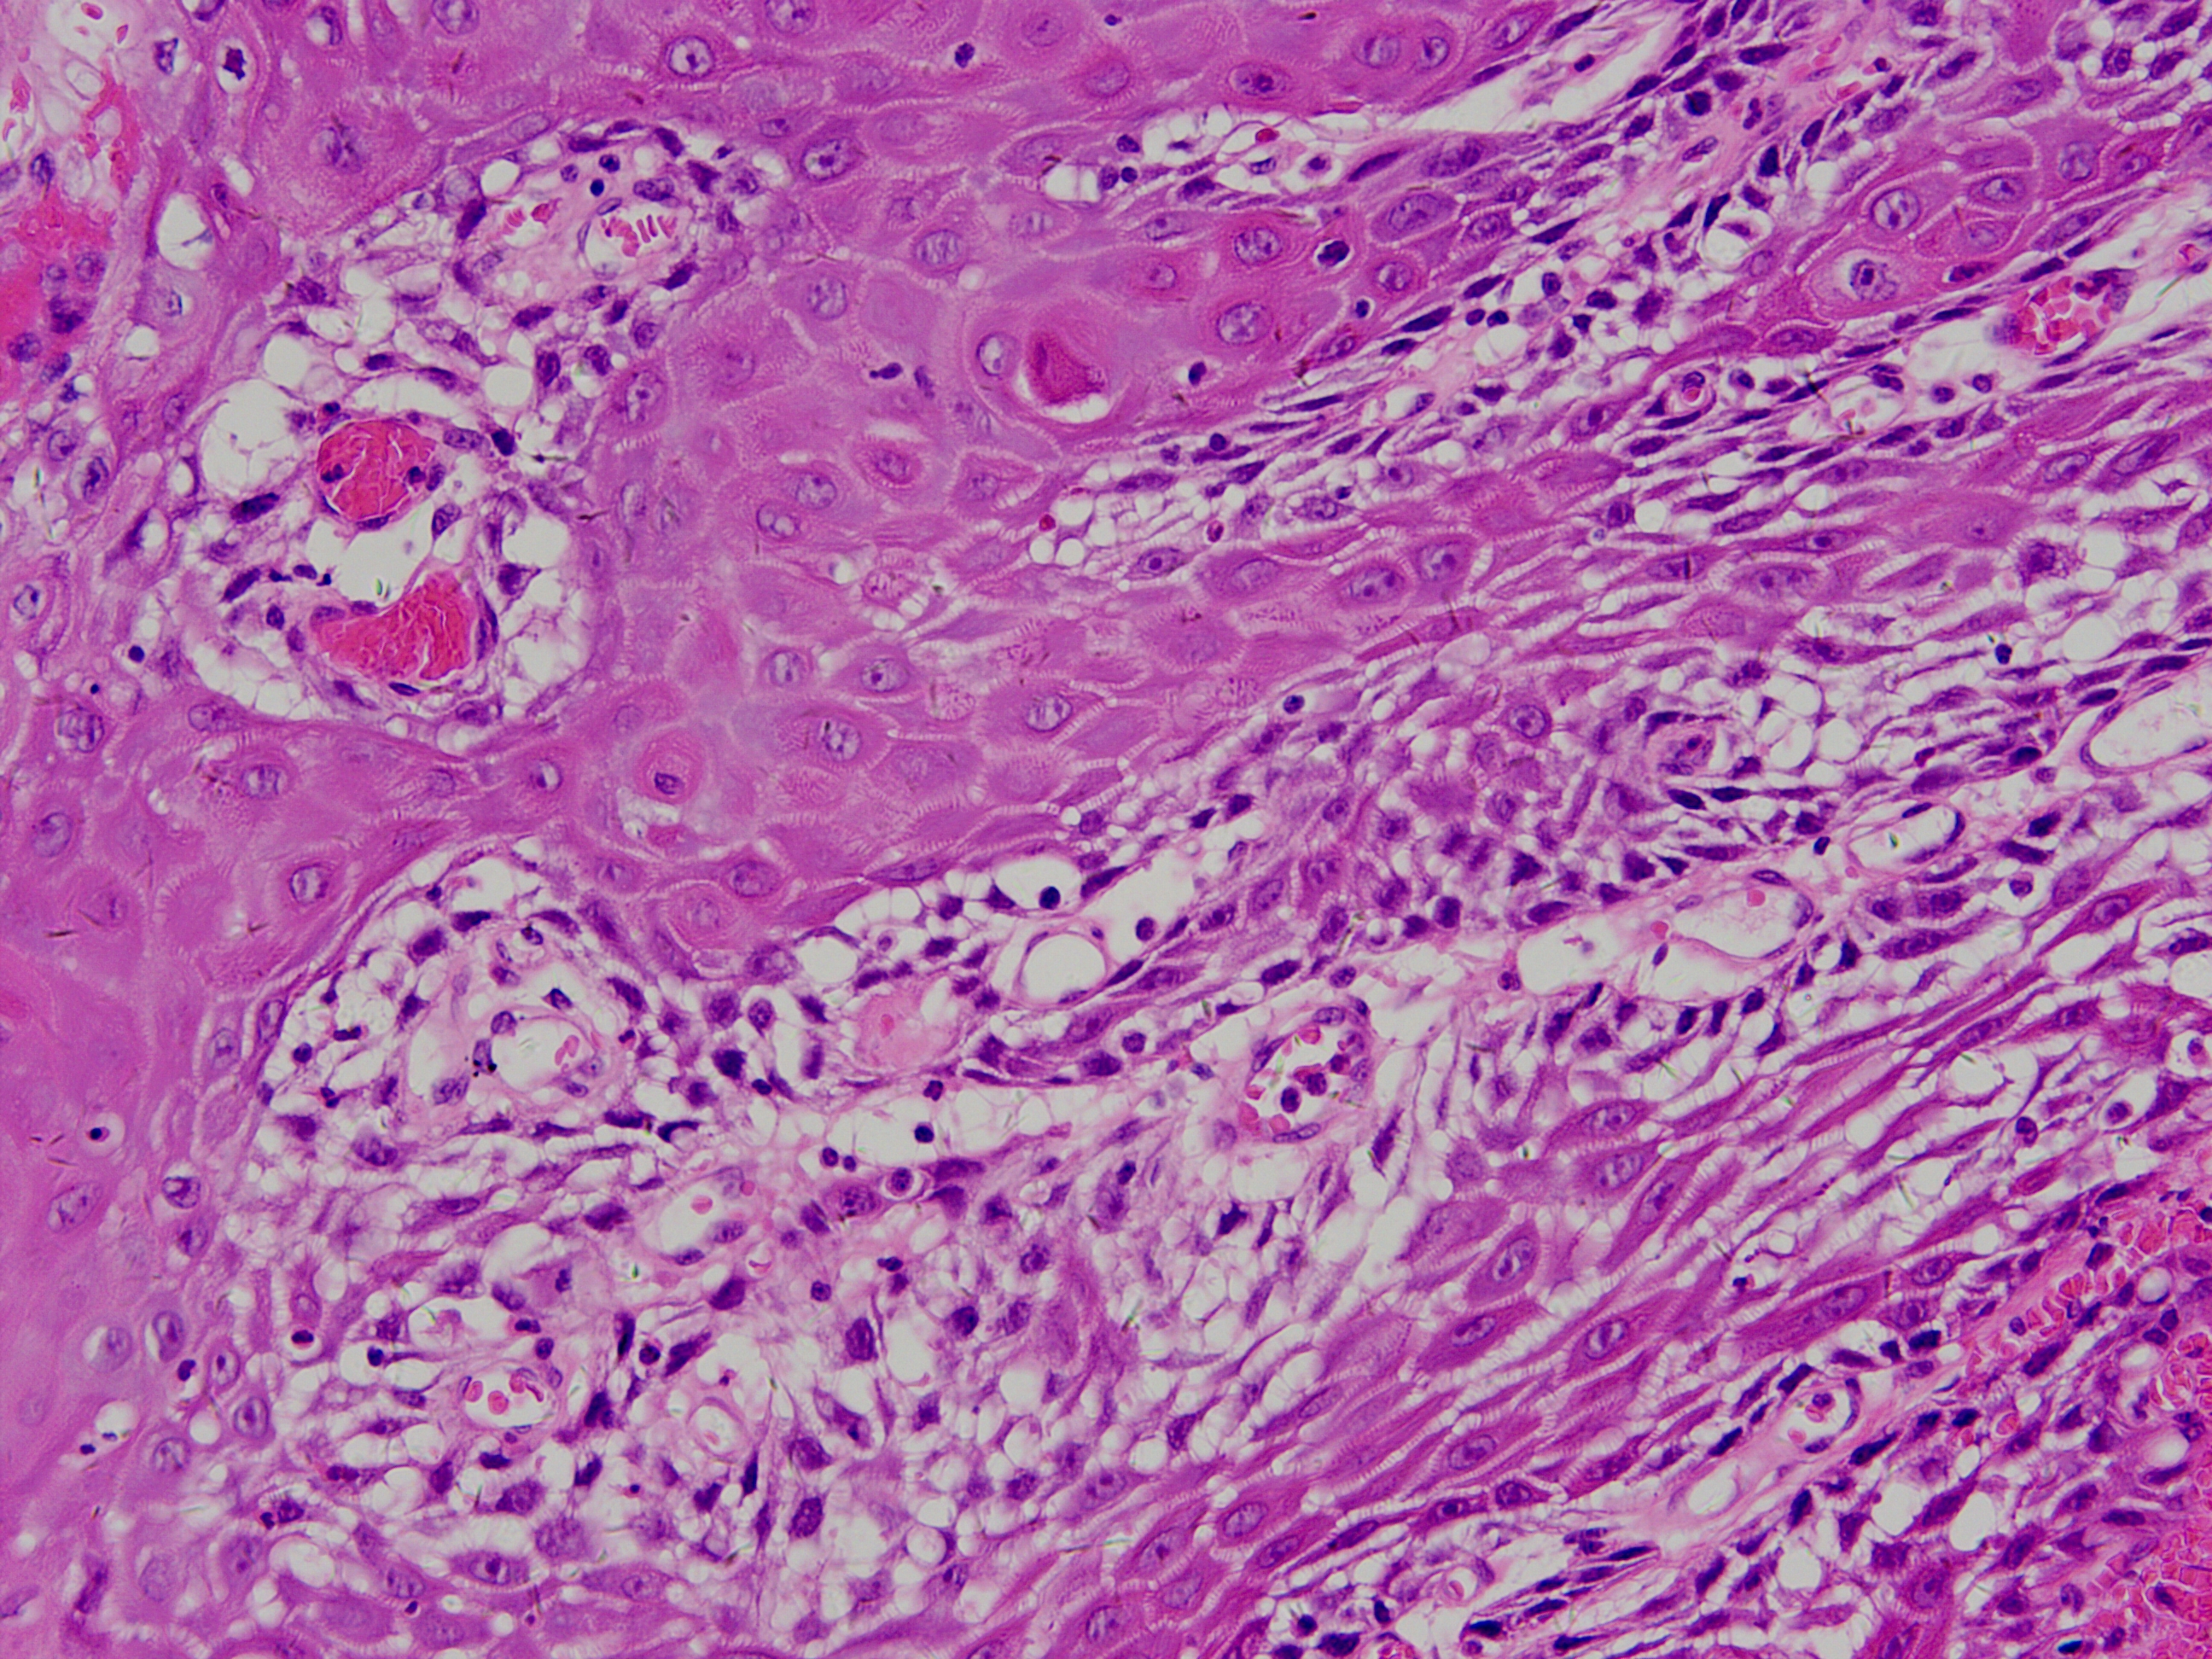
Figure 1. H&E, original magnification ×200.
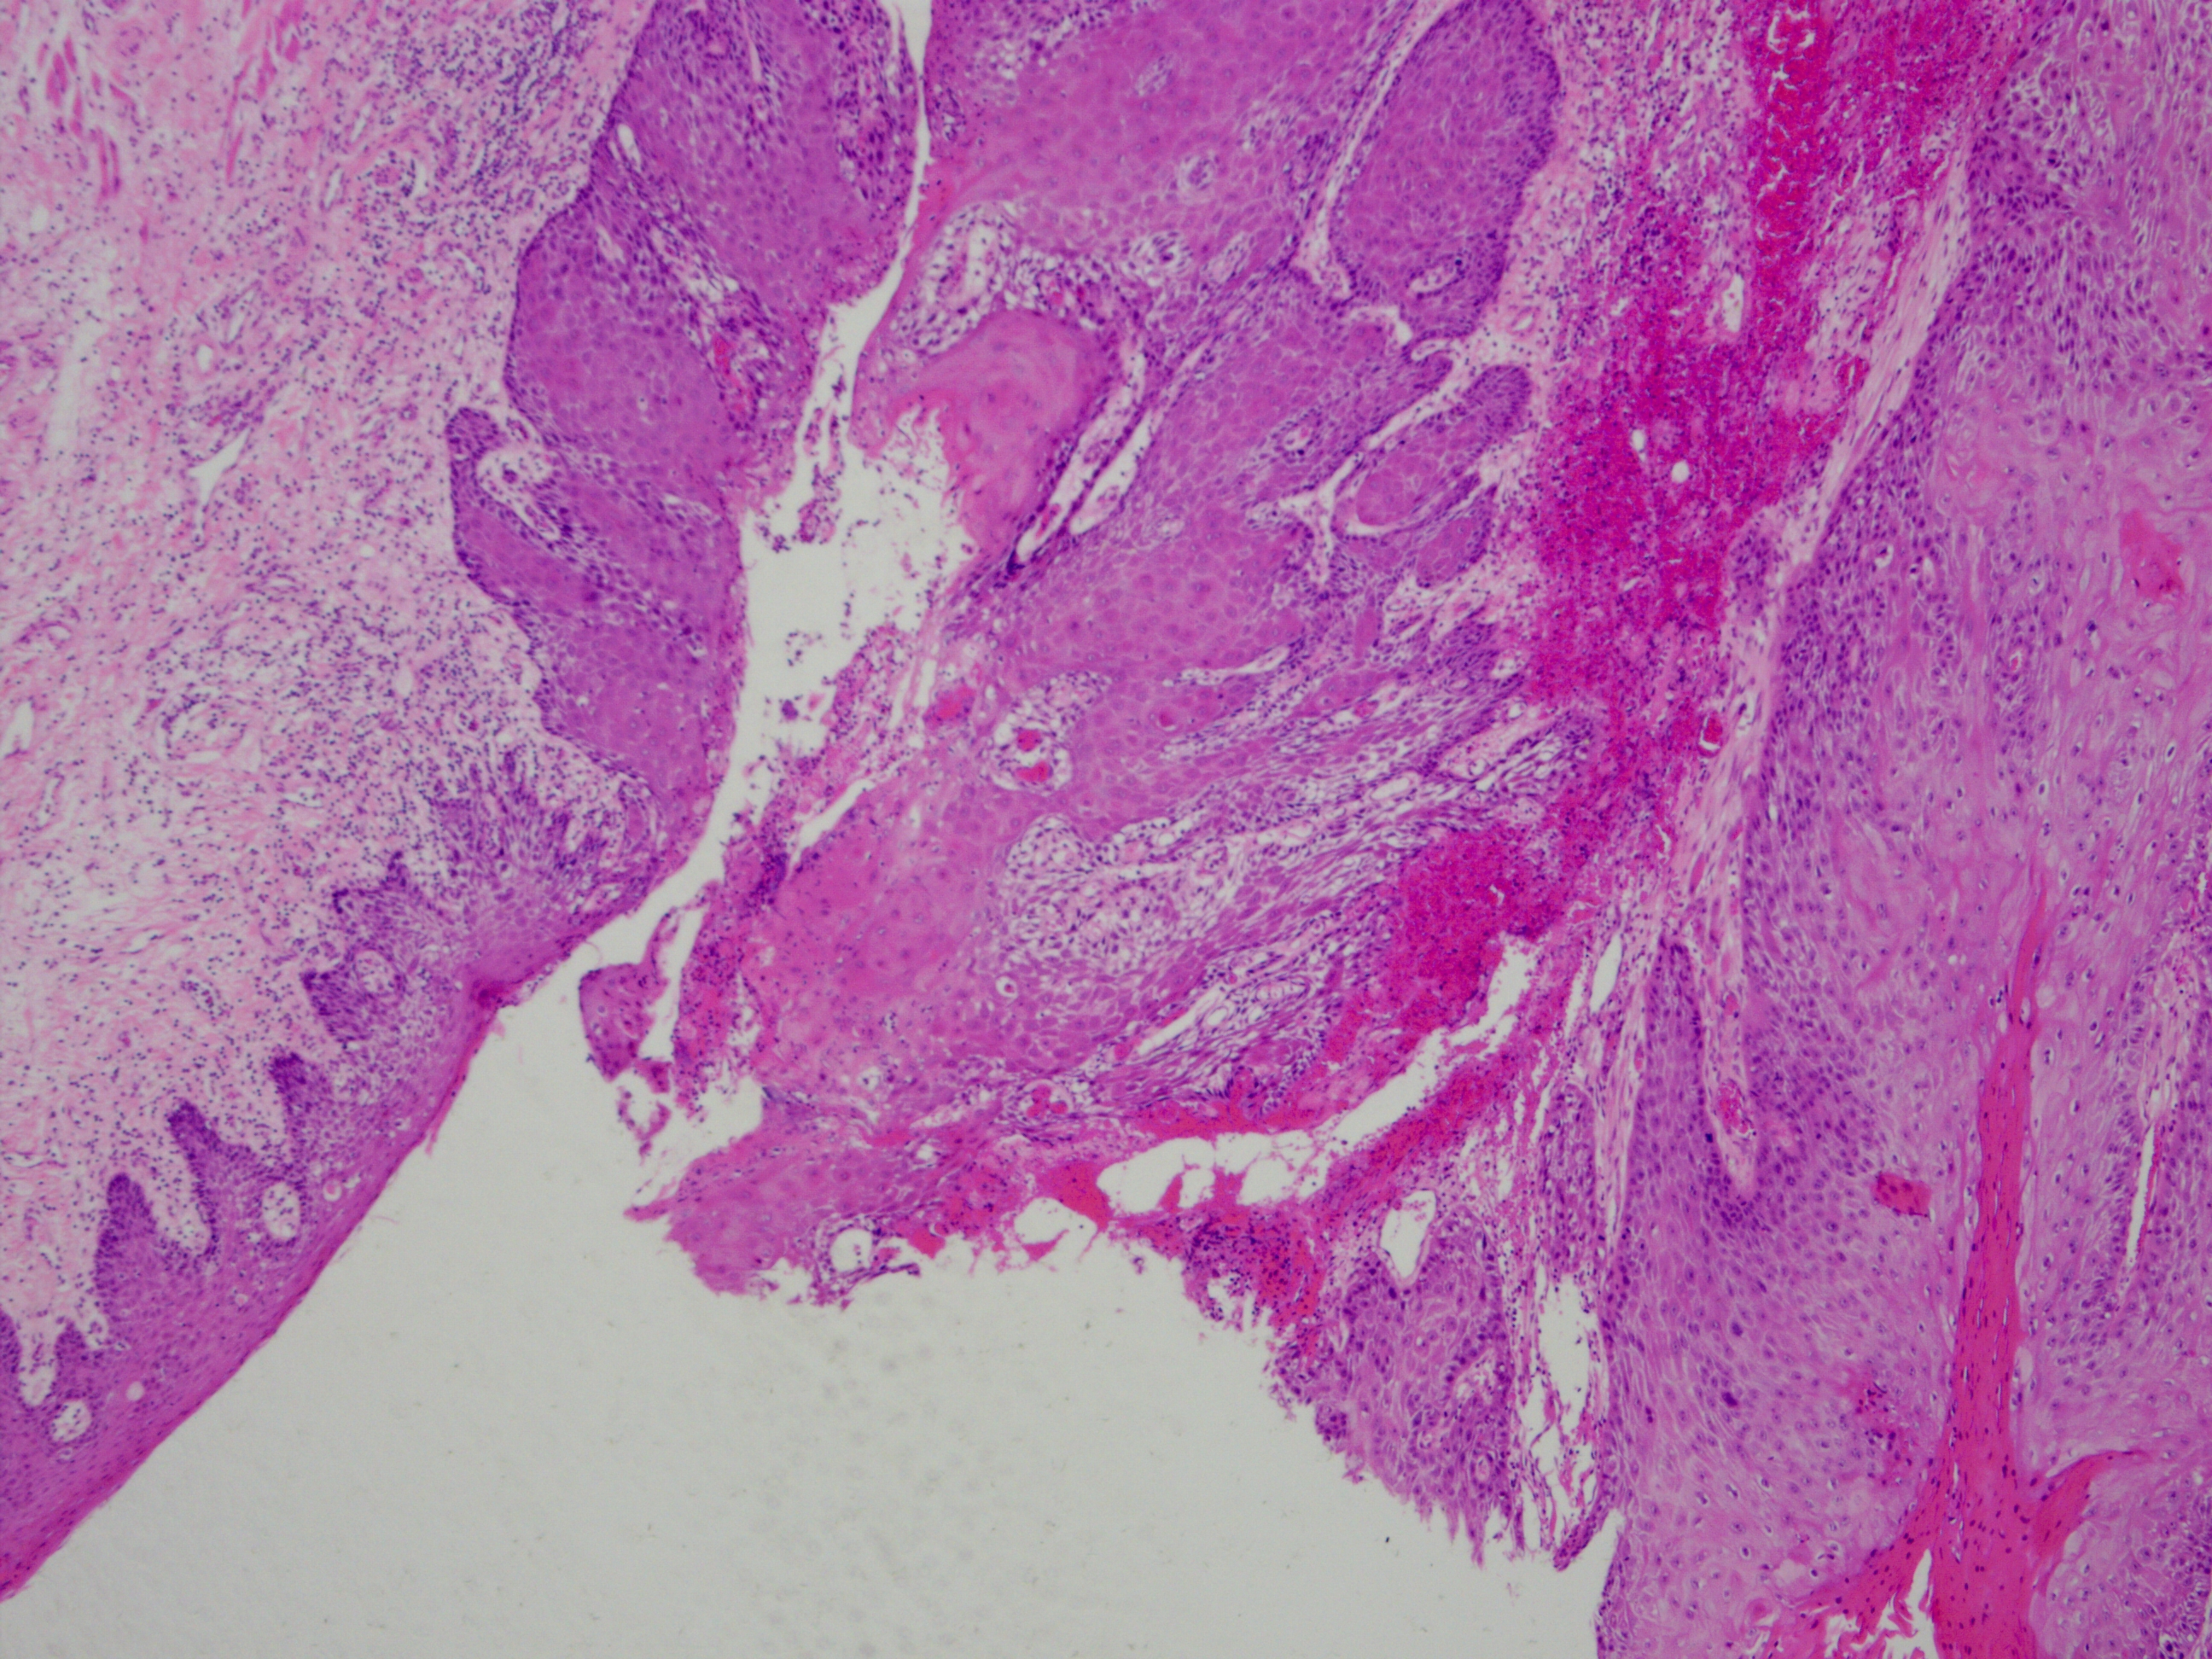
Figure 2. H&E, original magnification ×40.
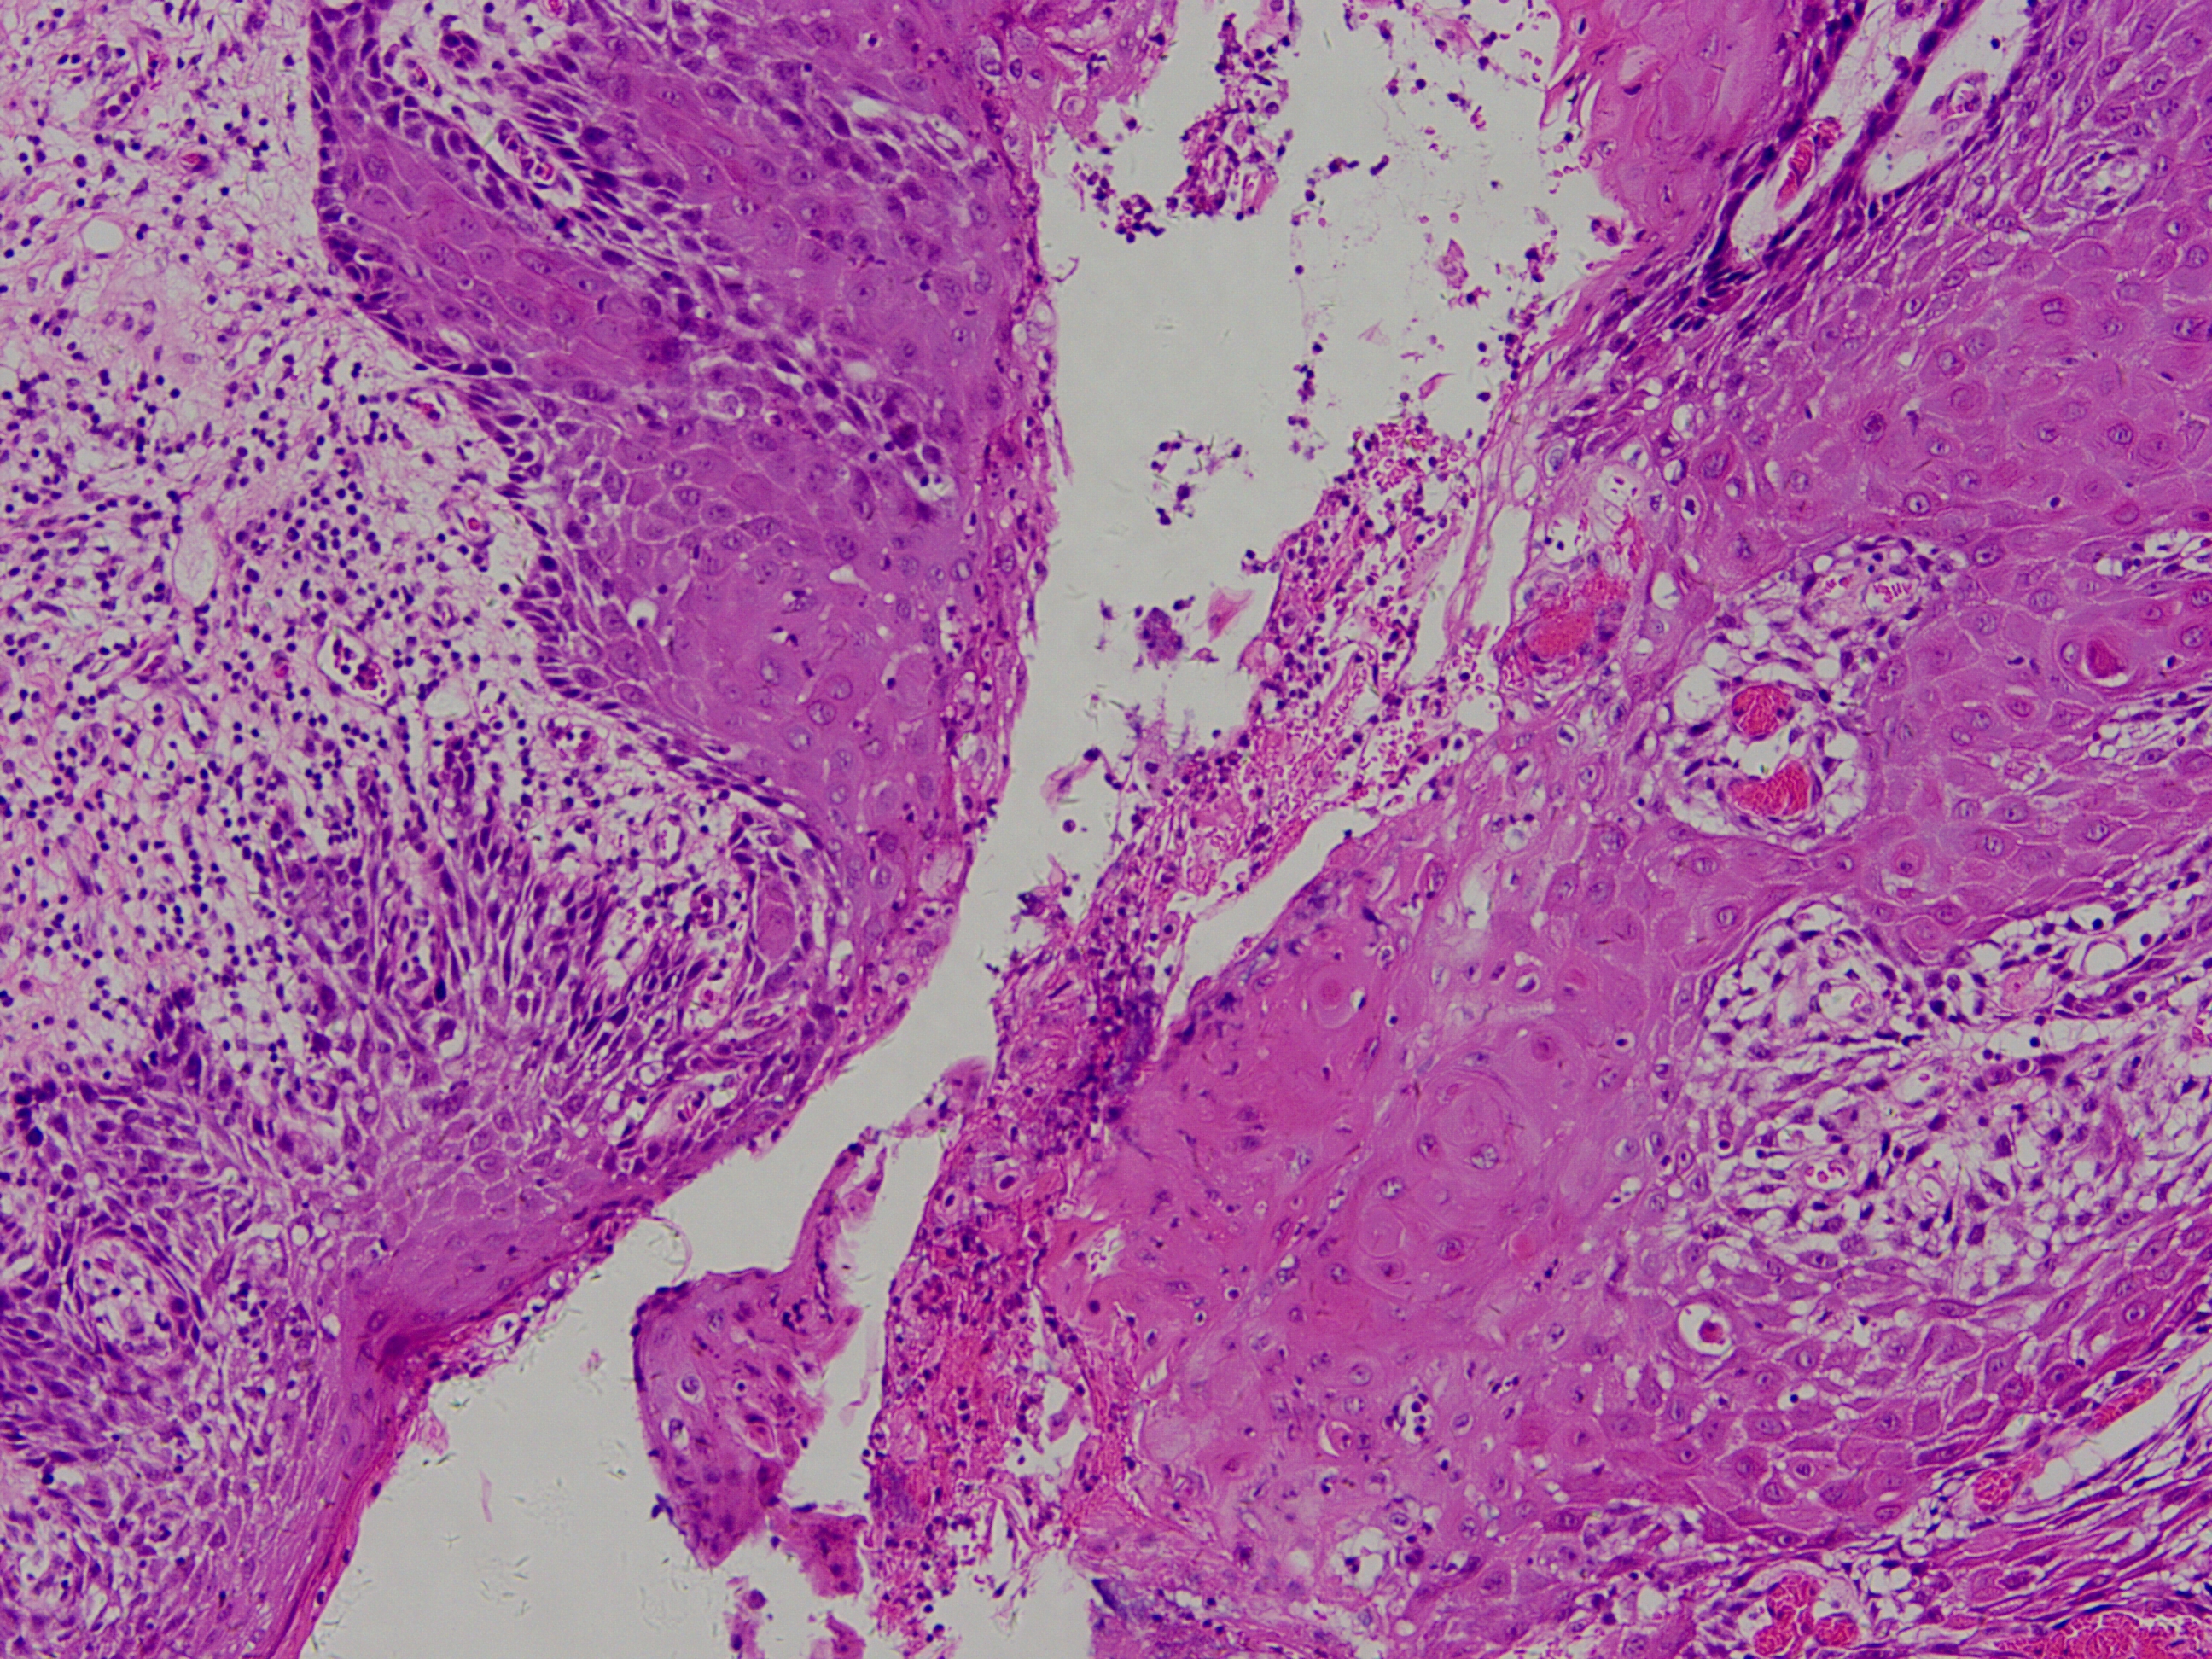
Figure 3. H&E, original magnification ×100.
Formalin-fixed, paraffin-embedded tissue from the tongue, stained with H&E; three microscope photos from the tumor.
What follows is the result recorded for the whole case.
The tumor was diagnosed as well differentiated squamous cell carcinoma (G1).